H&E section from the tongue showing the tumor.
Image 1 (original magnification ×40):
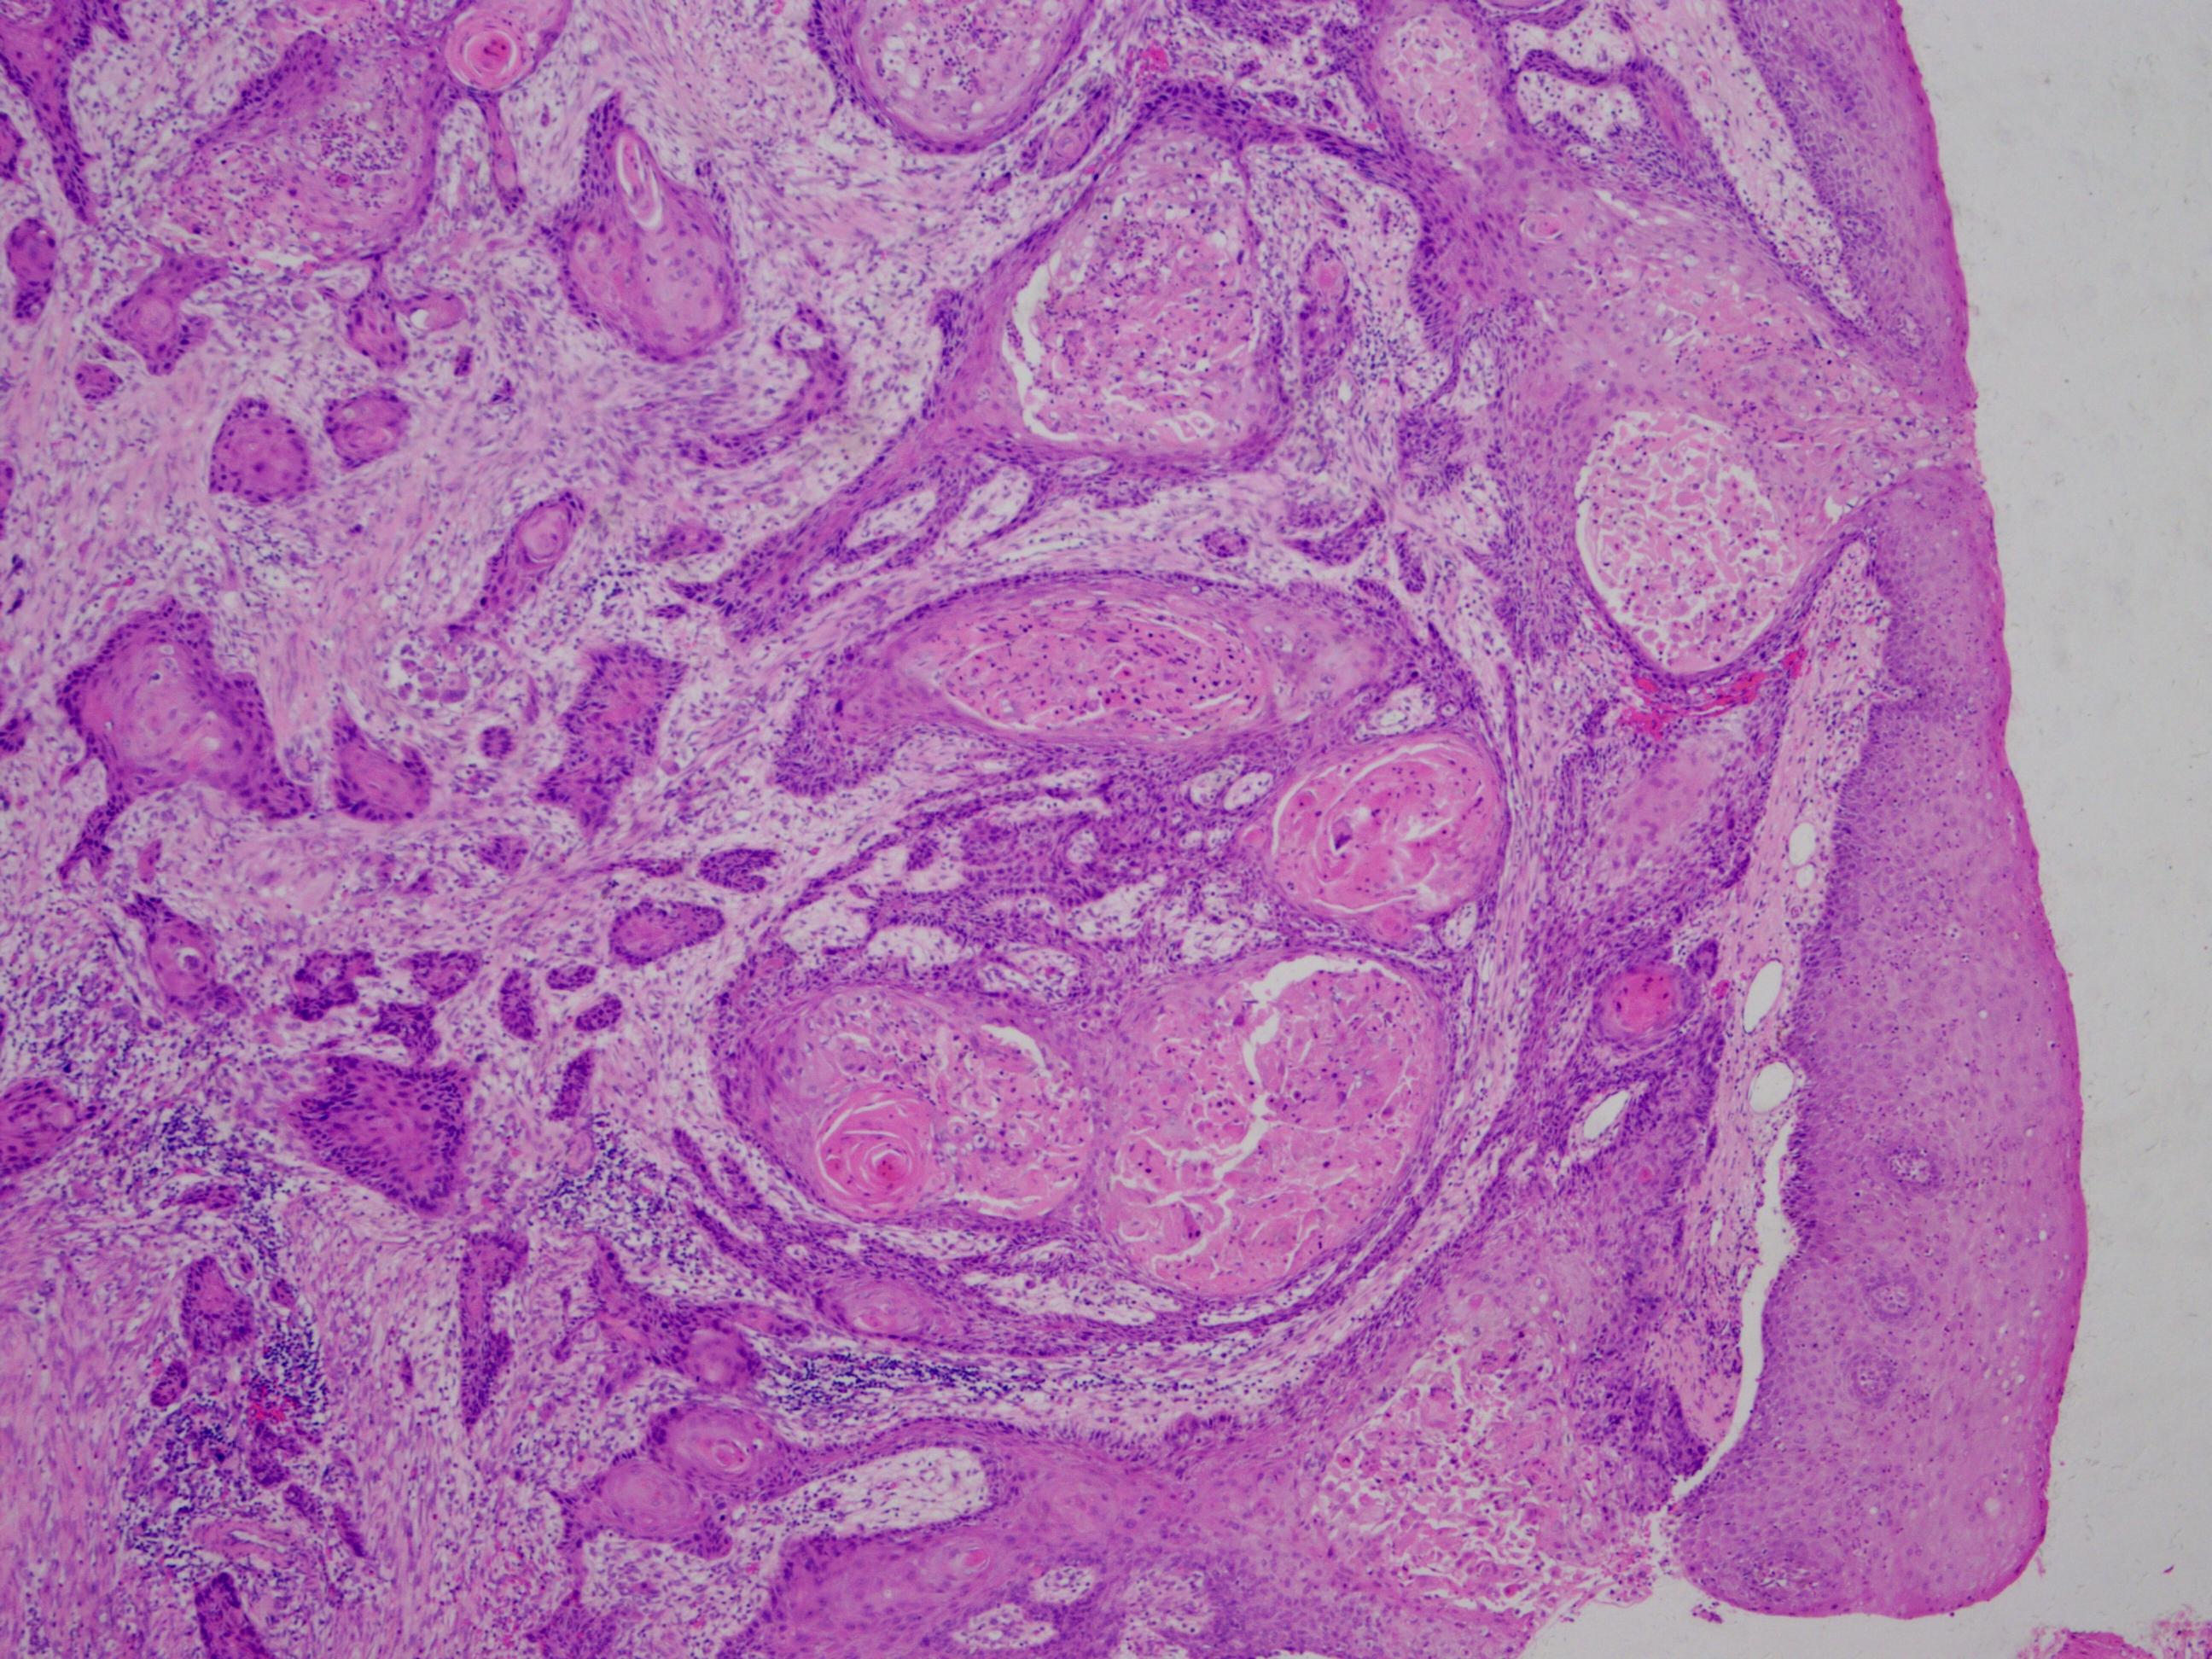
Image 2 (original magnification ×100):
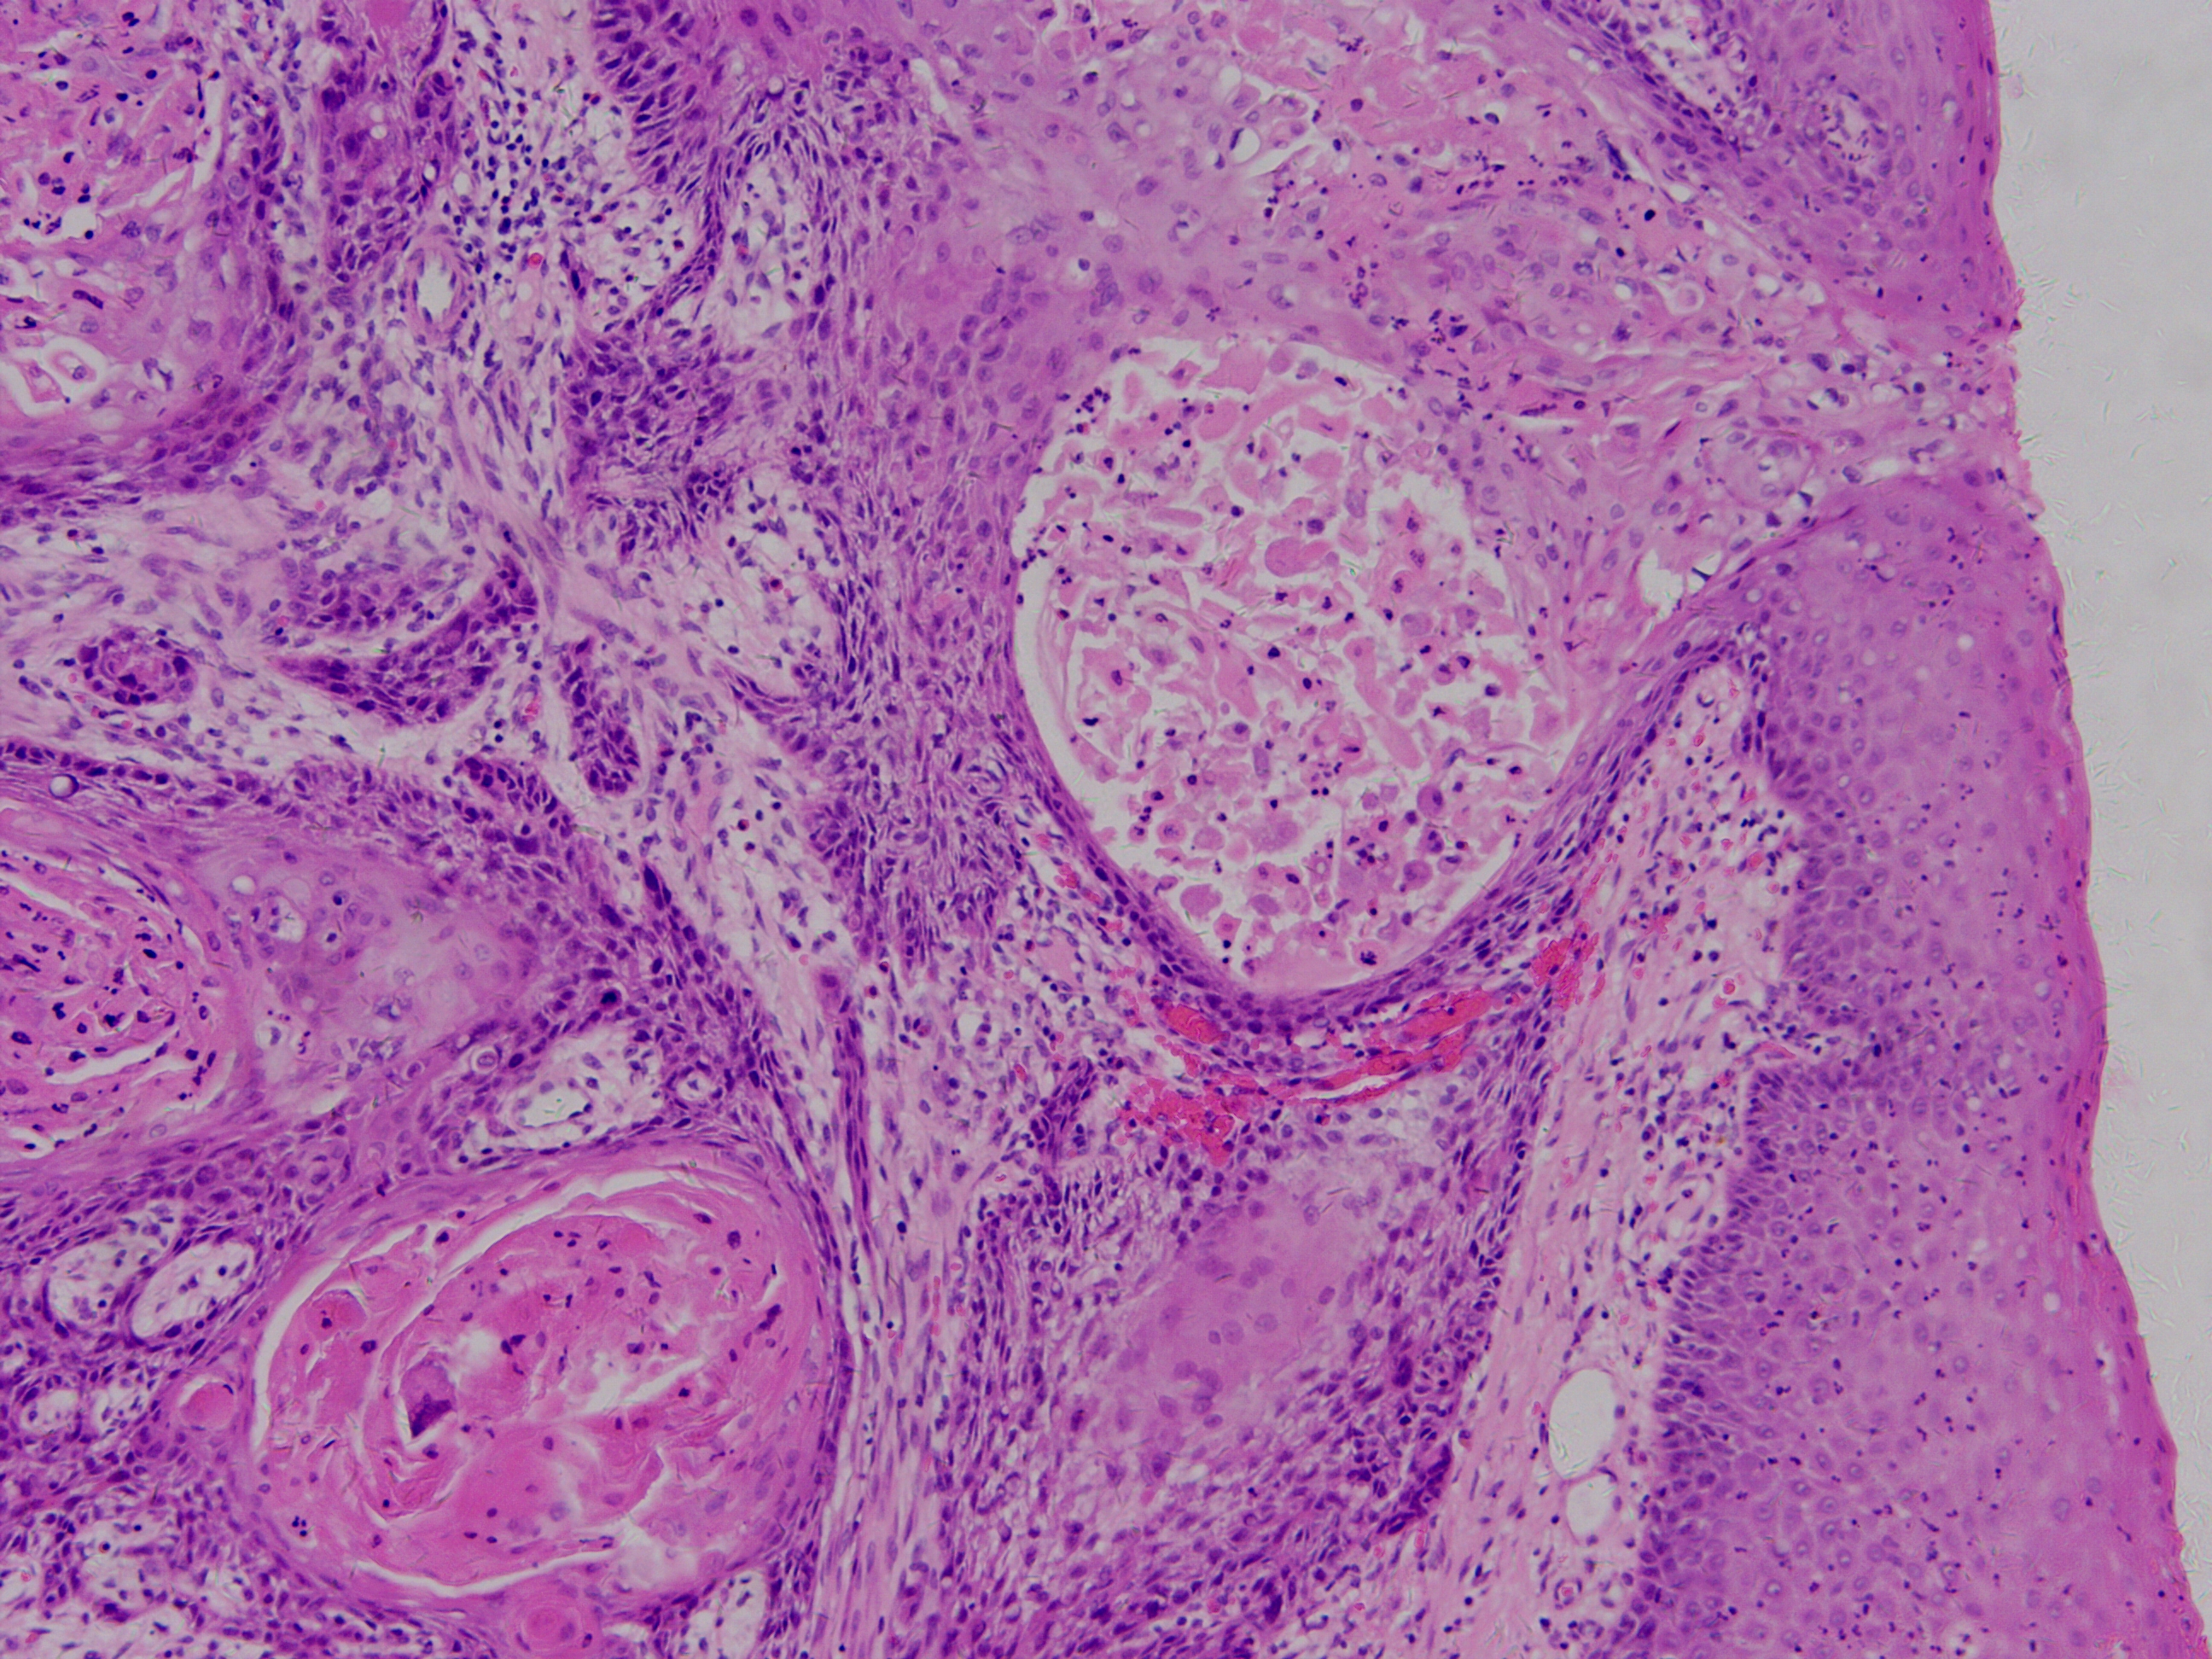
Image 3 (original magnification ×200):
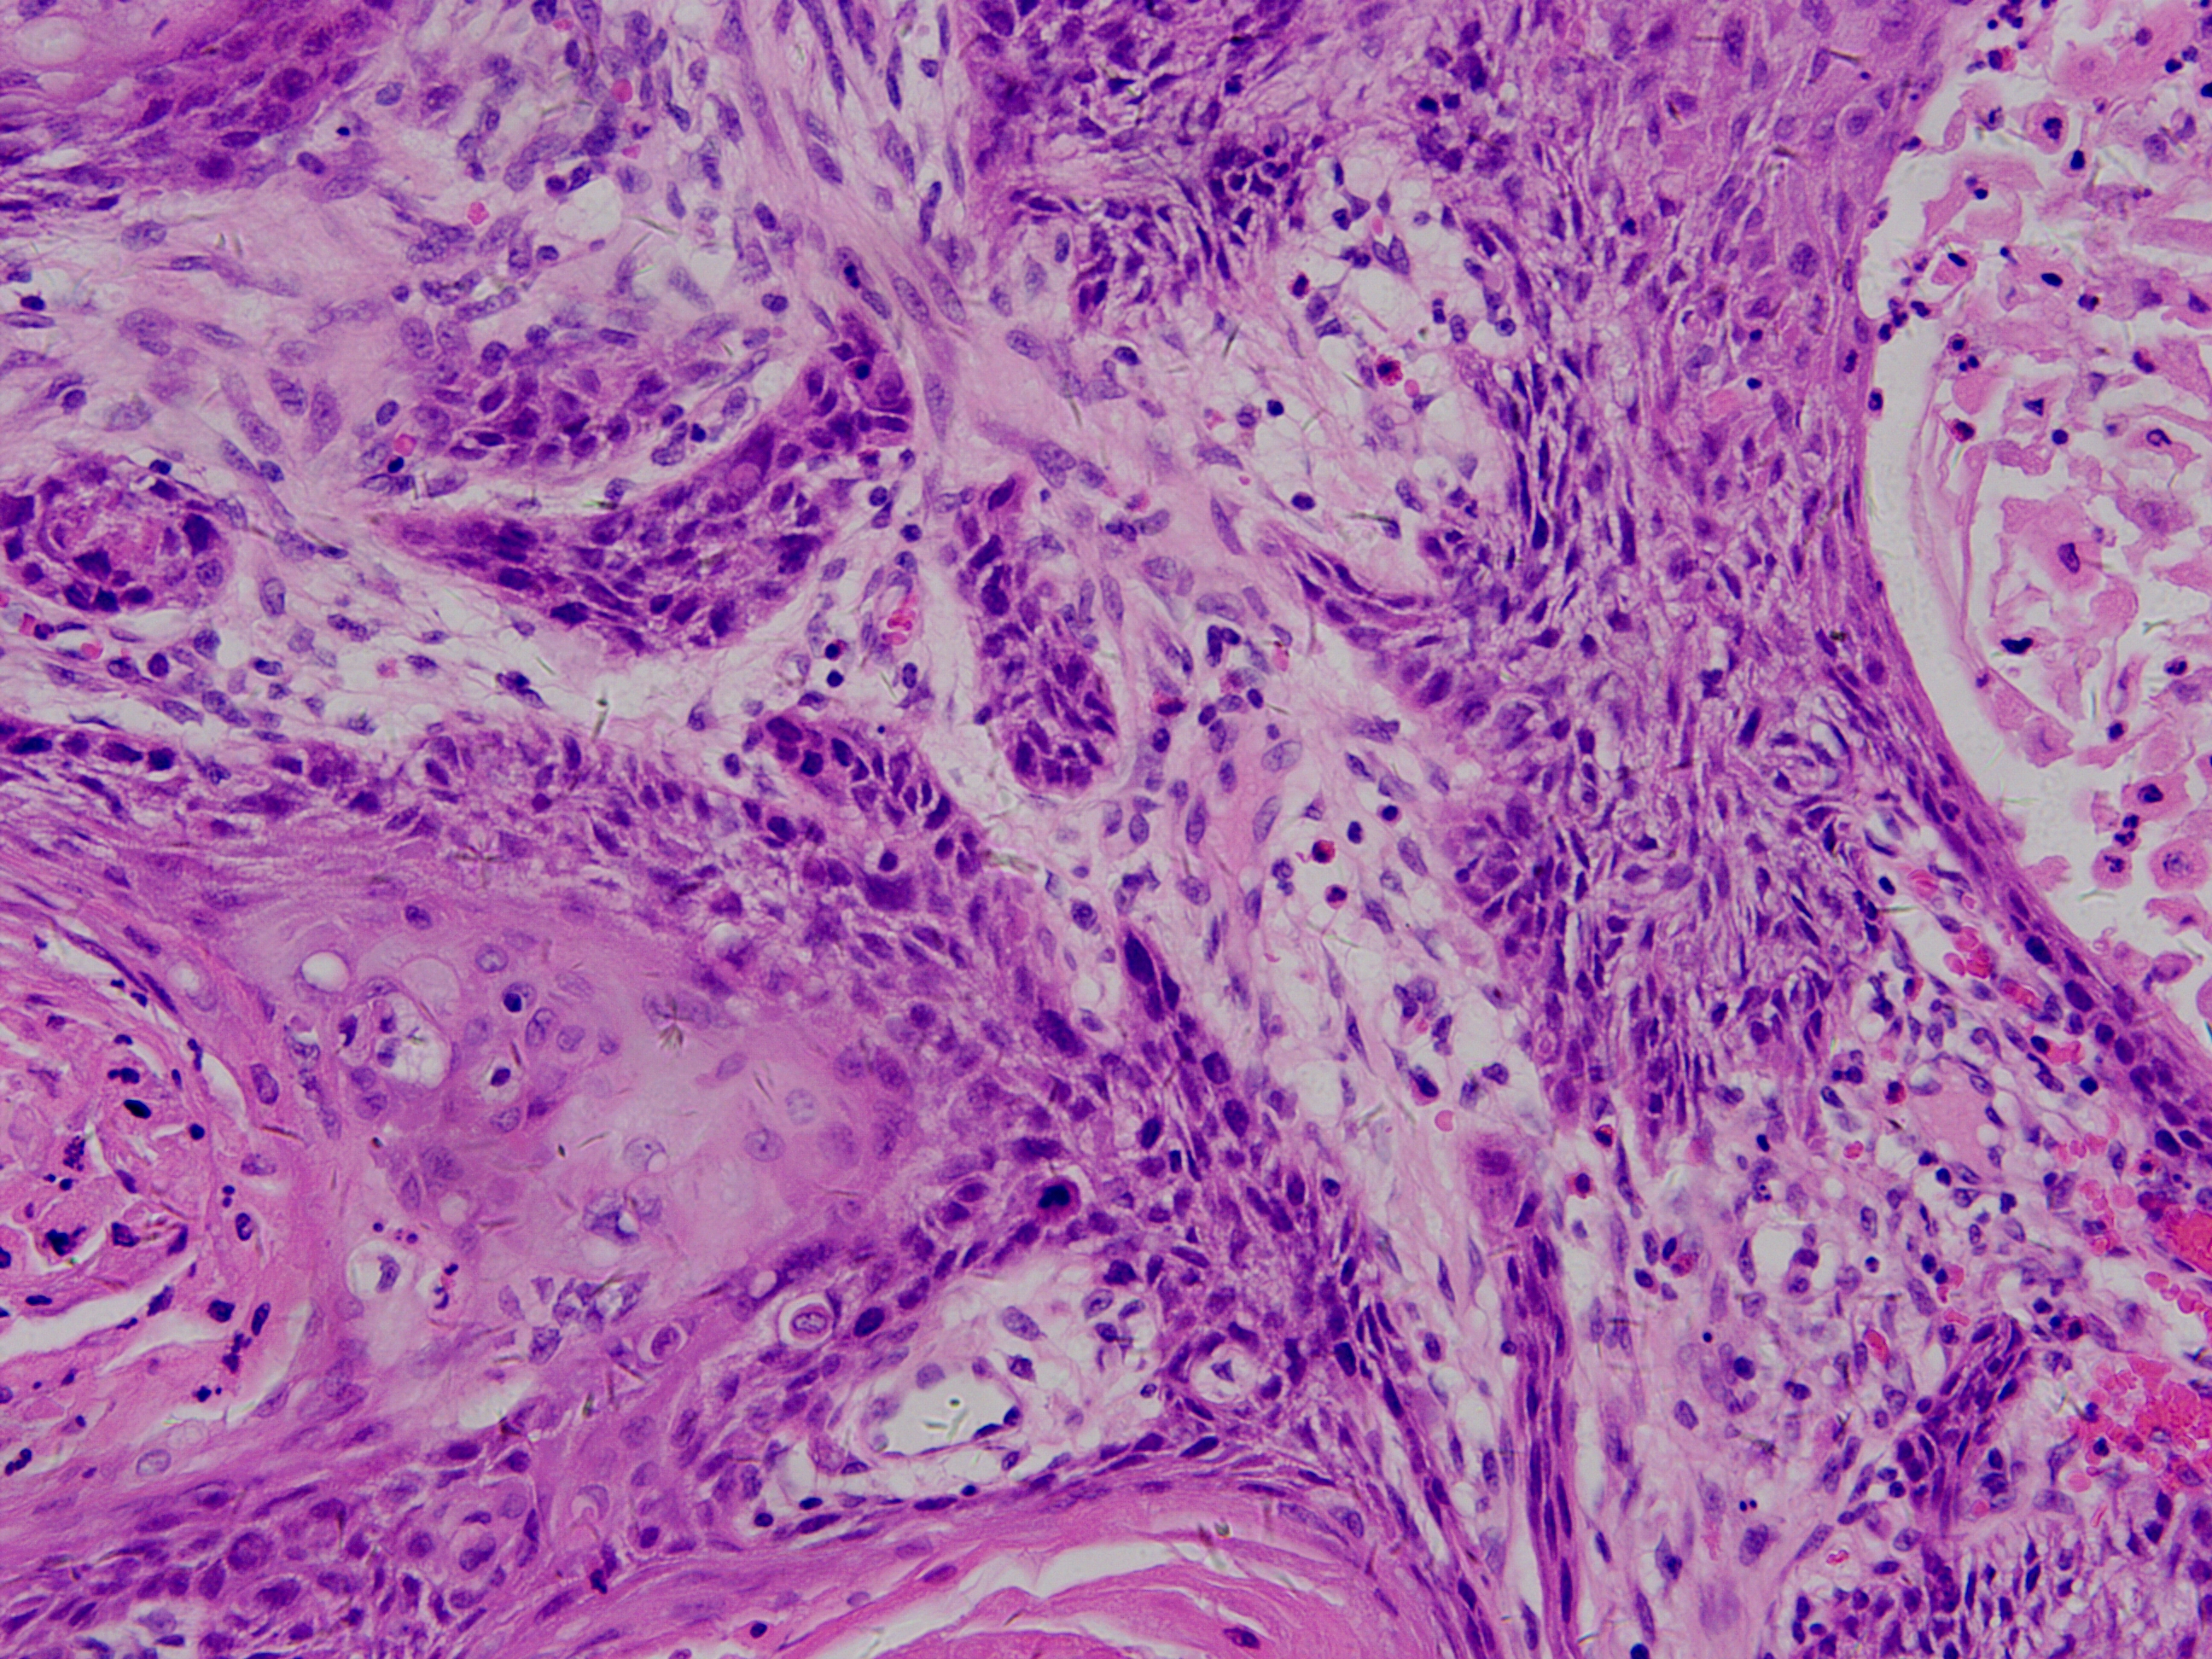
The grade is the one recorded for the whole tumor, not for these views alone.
The recorded diagnosis is well differentiated squamous cell carcinoma (G1).